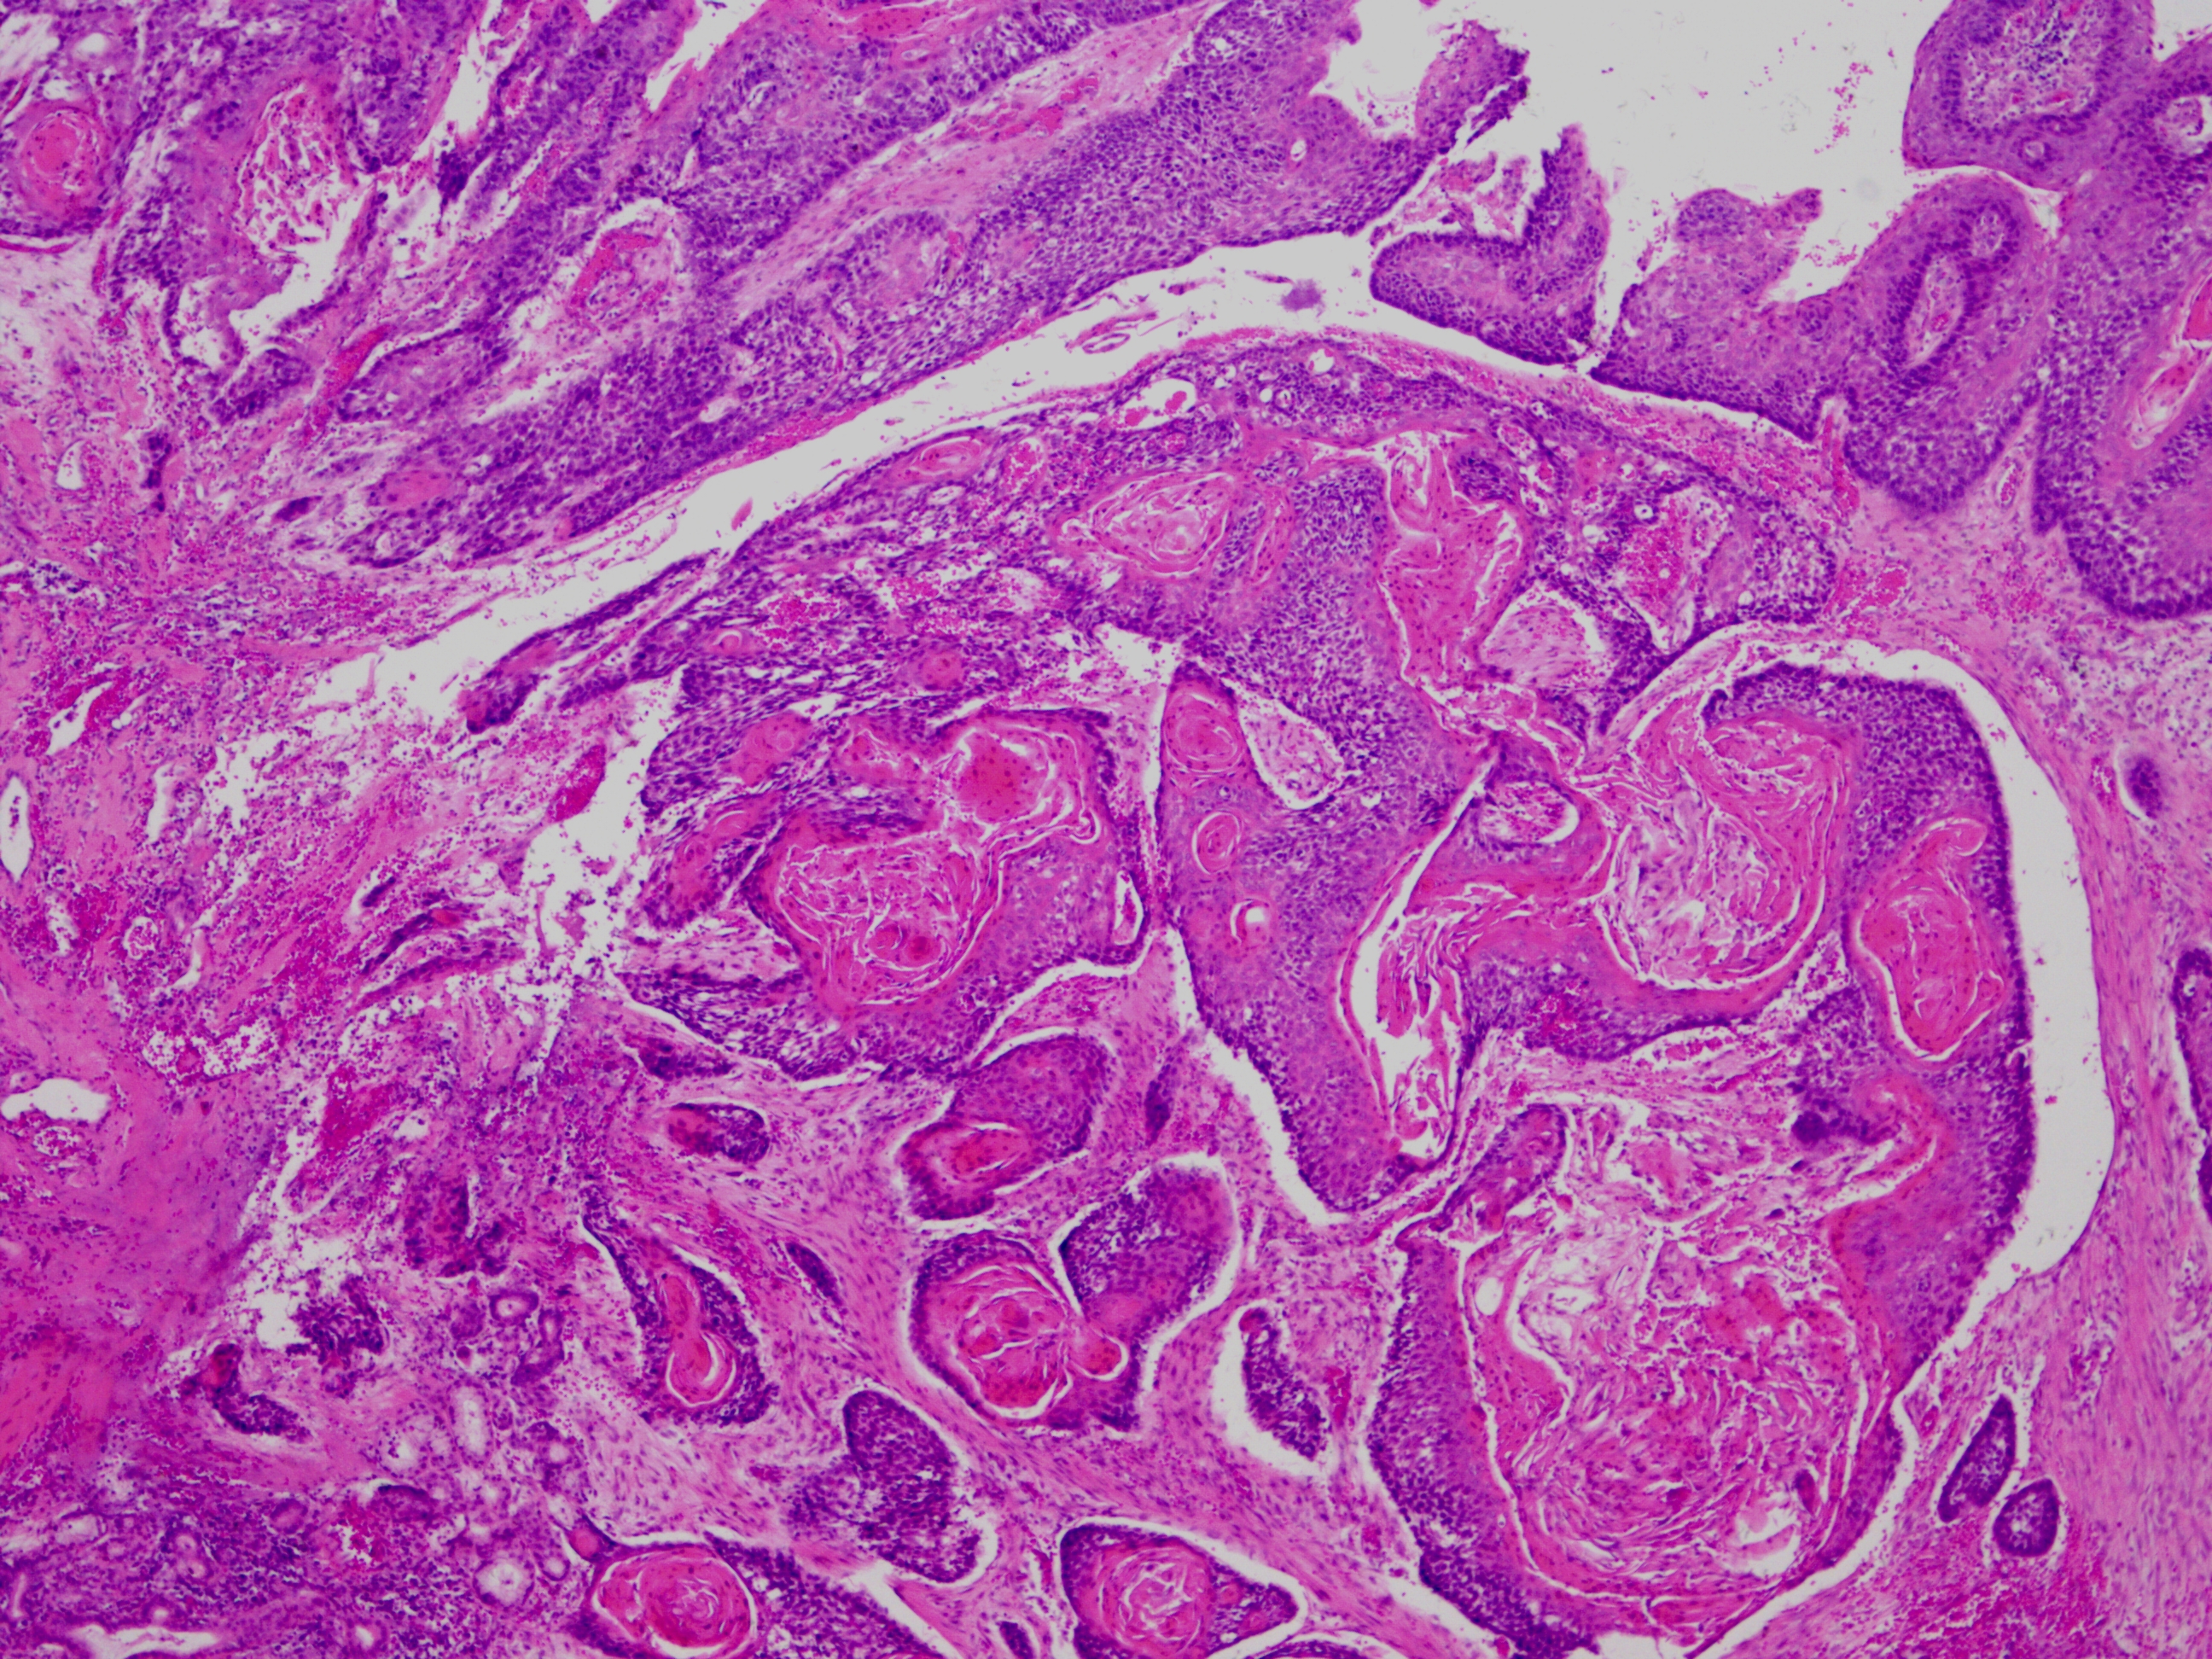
Figure 1. H&E, original magnification ×40.
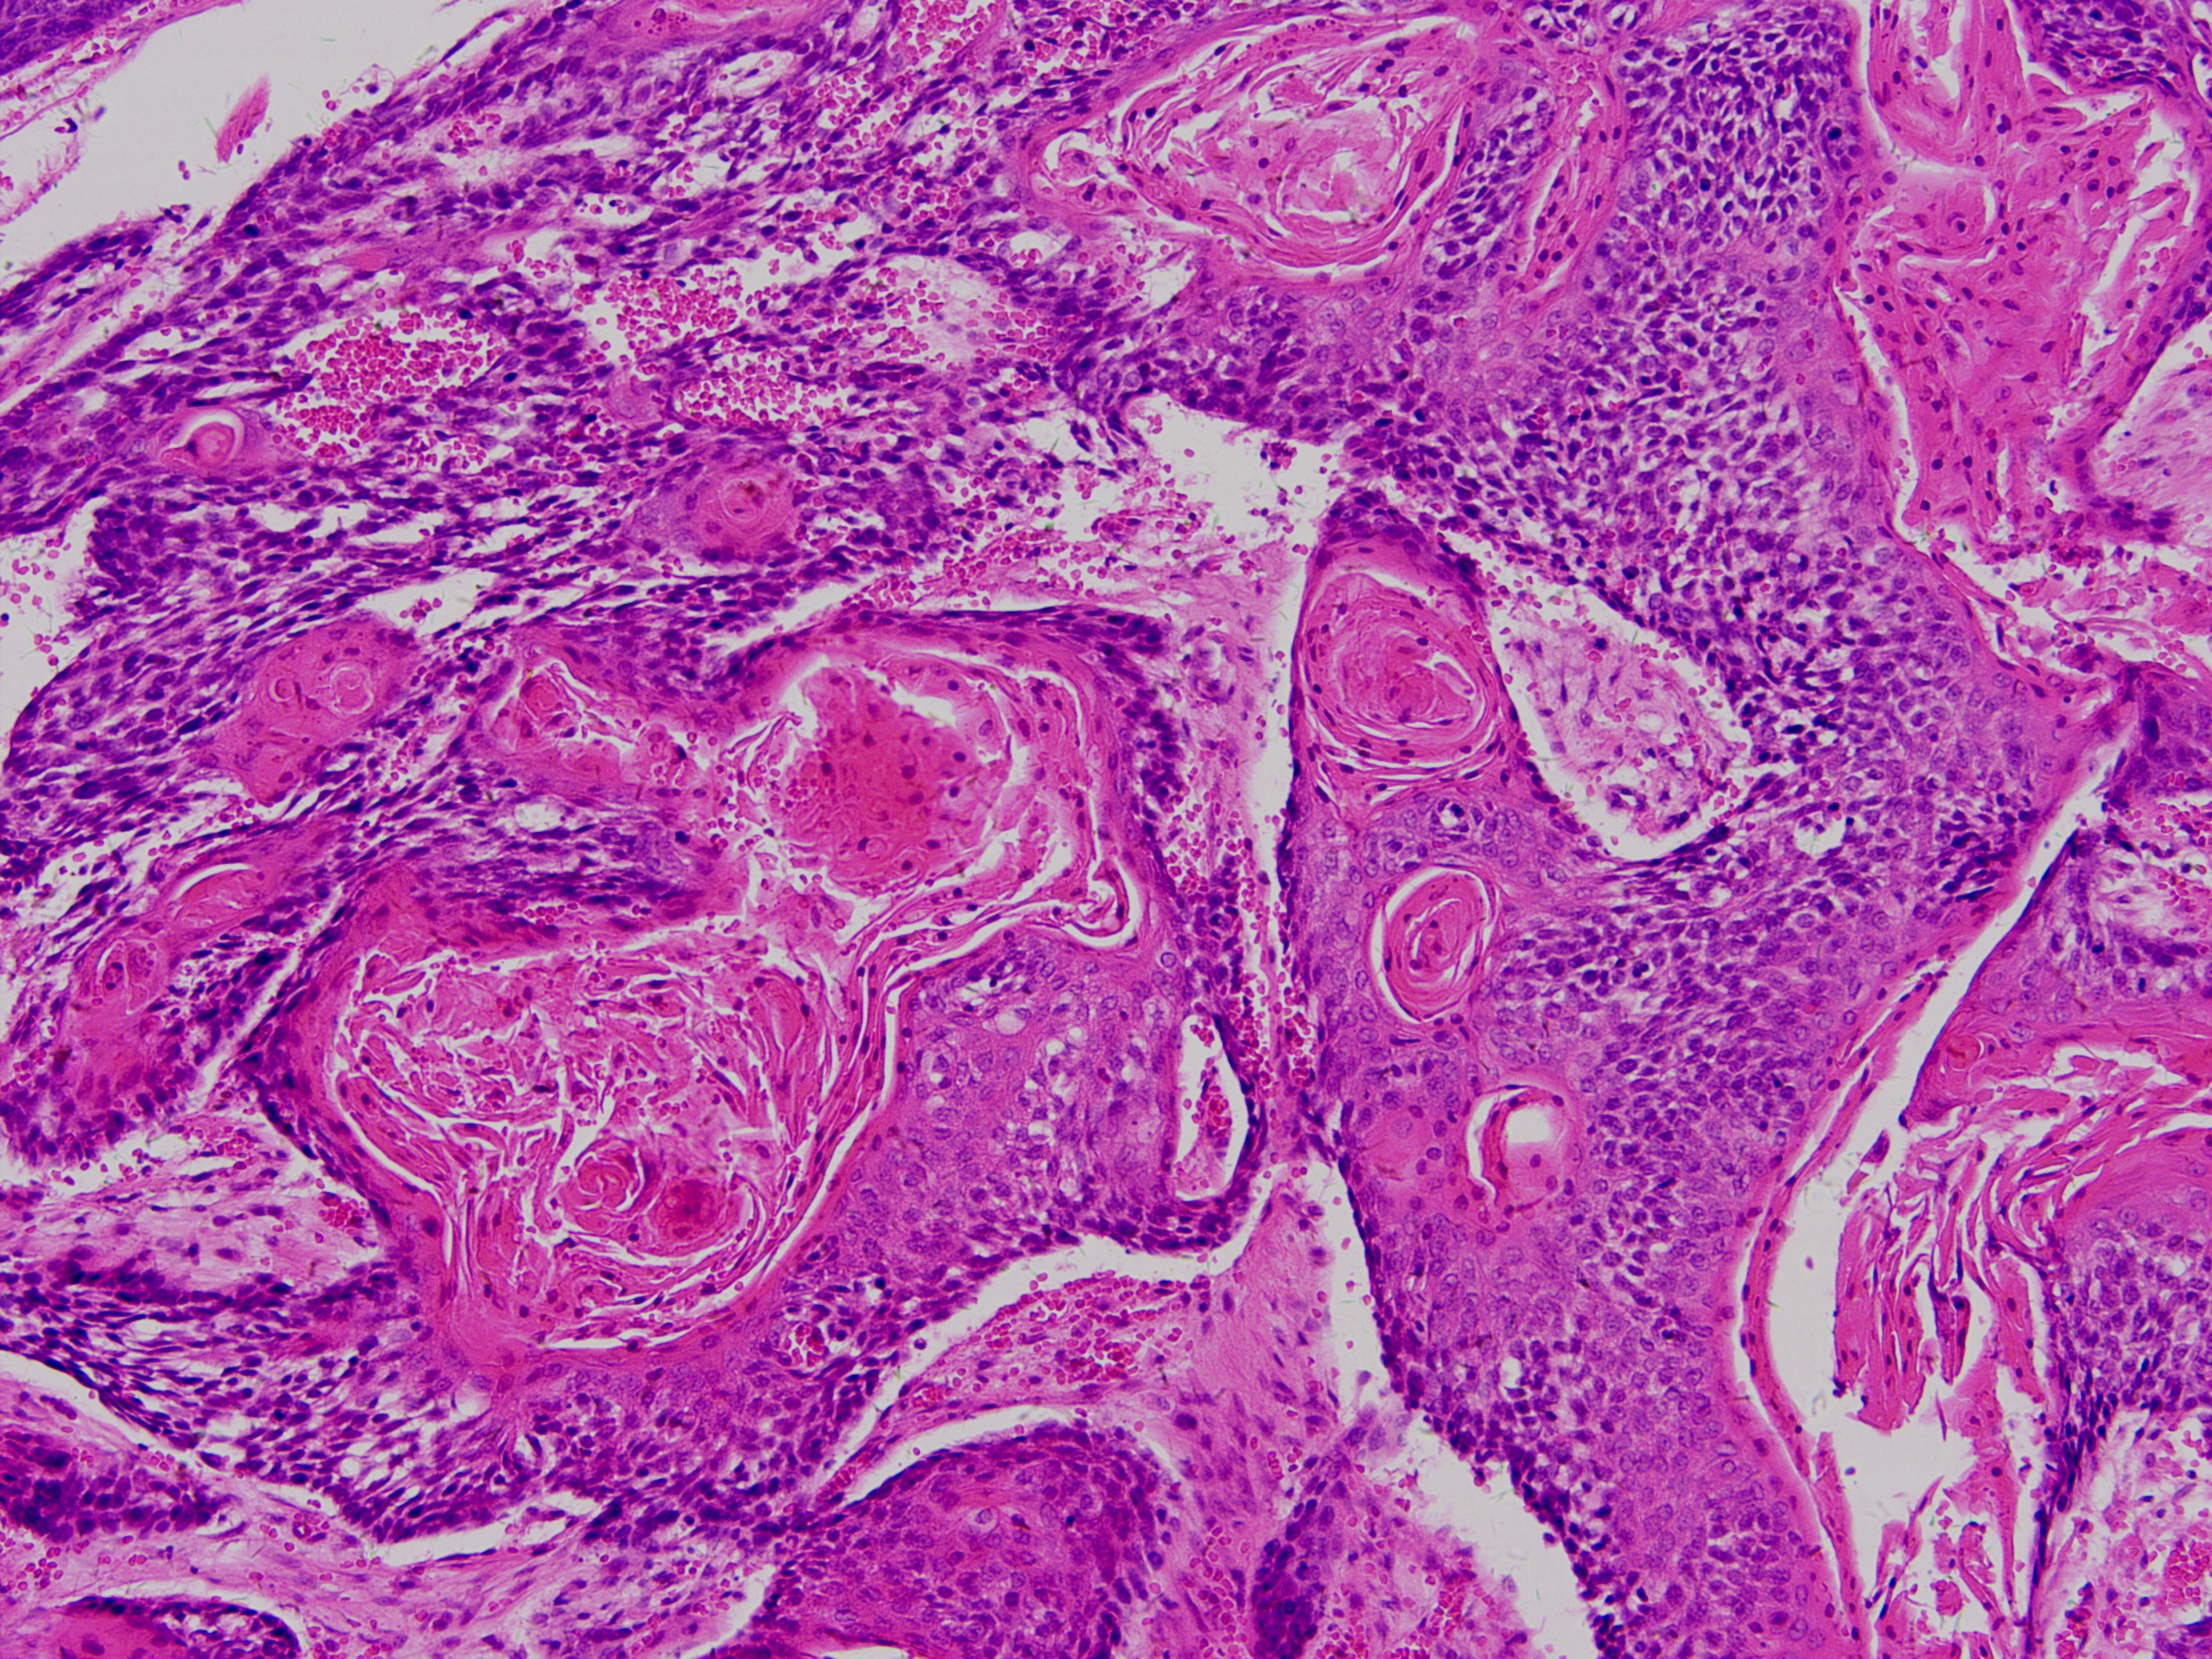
Figure 2. H&E, original magnification ×100.
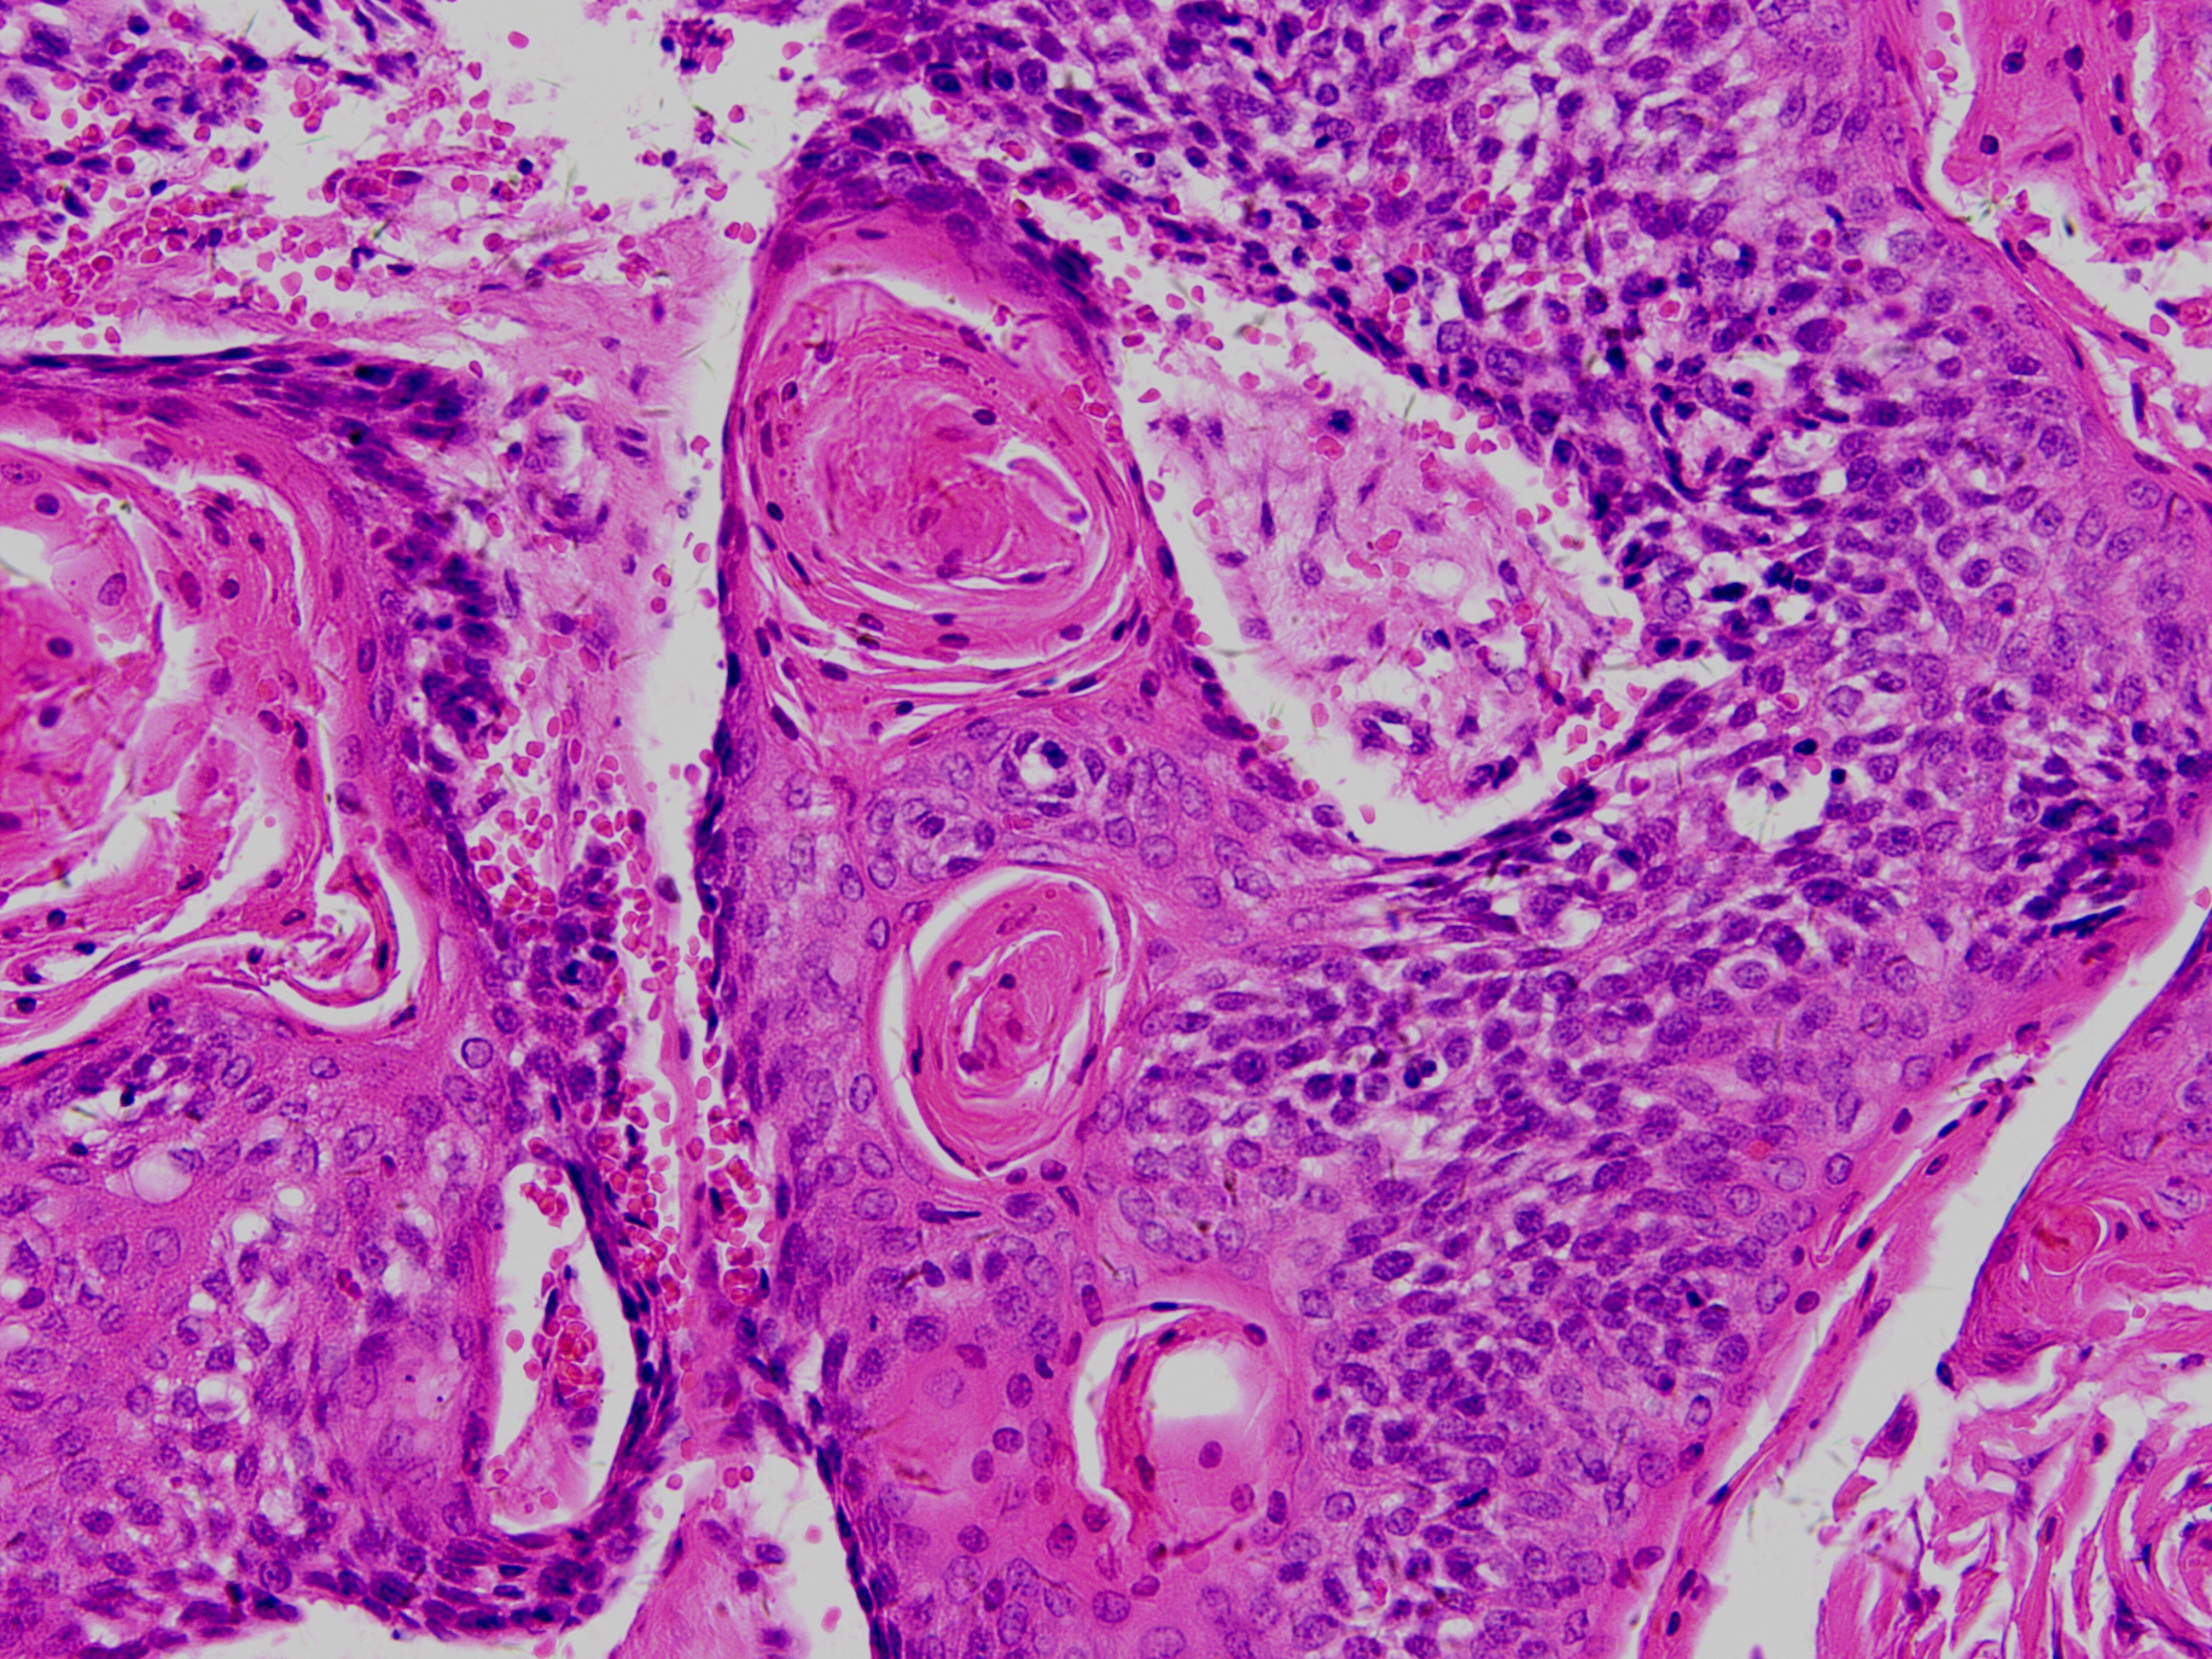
Figure 3. H&E, original magnification ×200.
H&E section from the gingiva or jaw showing the lesion.
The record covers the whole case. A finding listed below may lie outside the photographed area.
{
  "diagnosis": "oral squamous cell carcinoma",
  "differentiation": "moderately differentiated",
  "recorded_in_chart": {
    "perineural_invasion": false,
    "vascular_invasion": false,
    "lymph_node_metastasis": false,
    "resection_margin": "clear of tumor"
  }
}